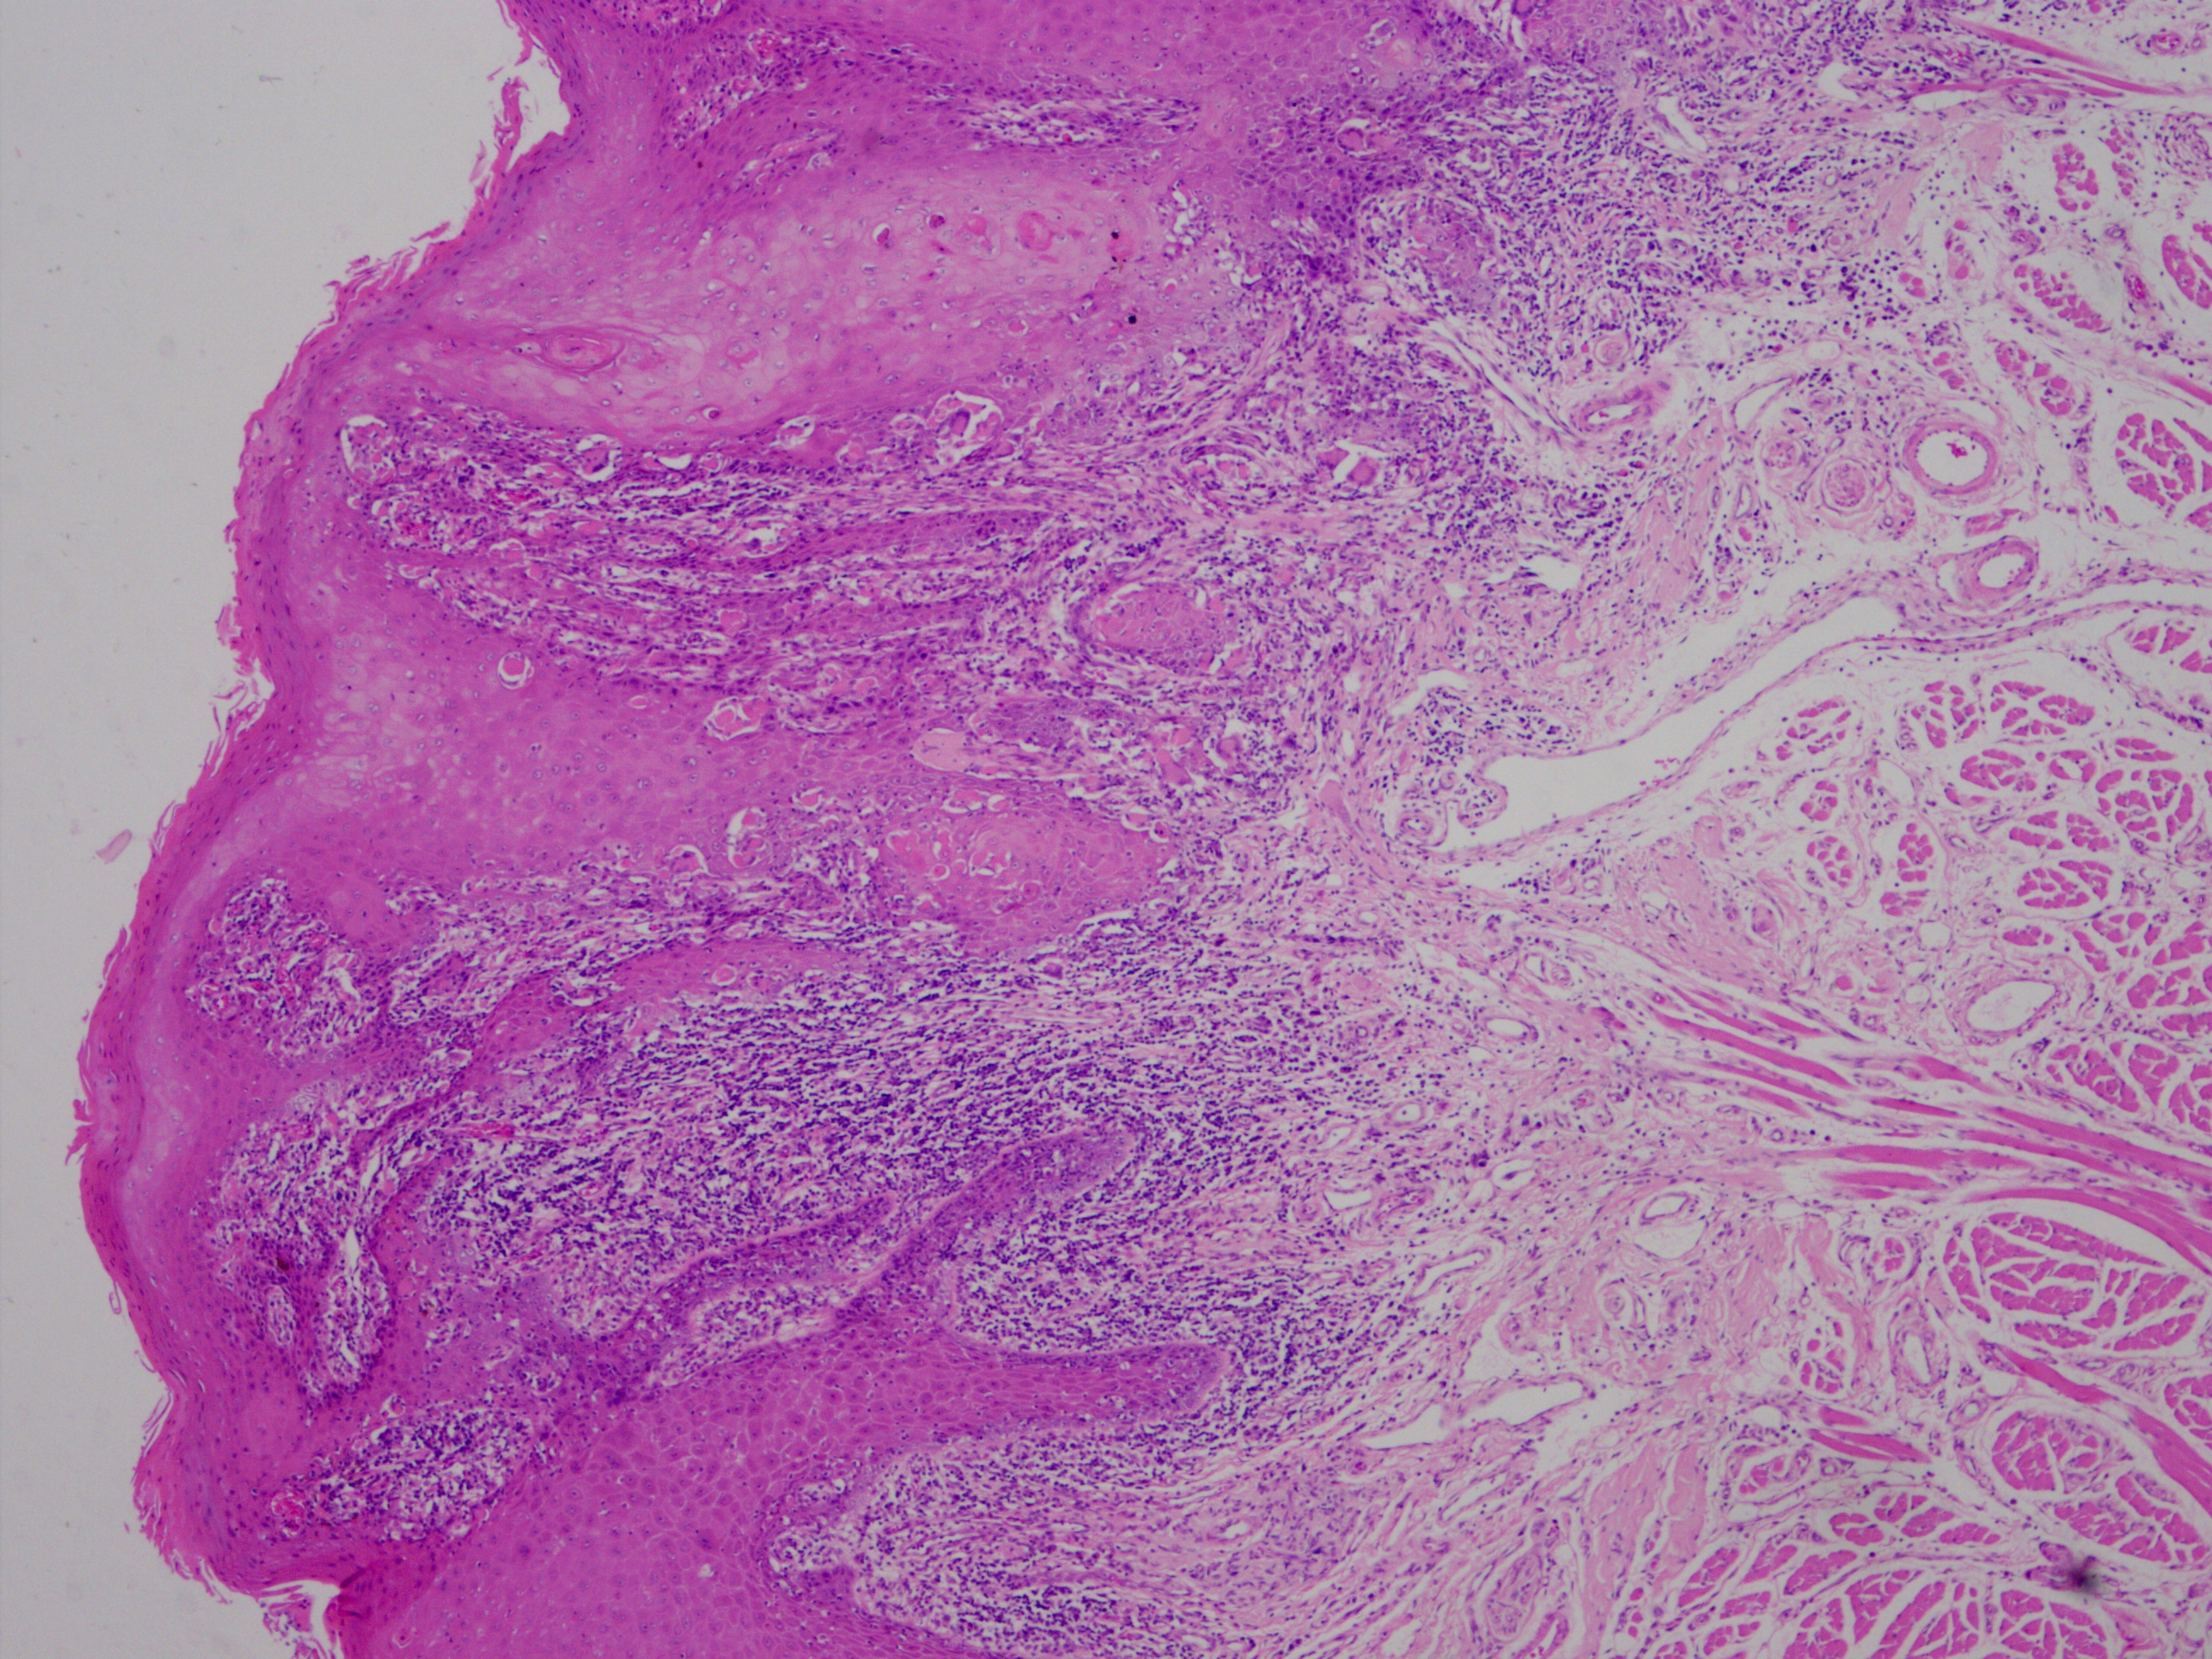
(H&E, original magnification x40)
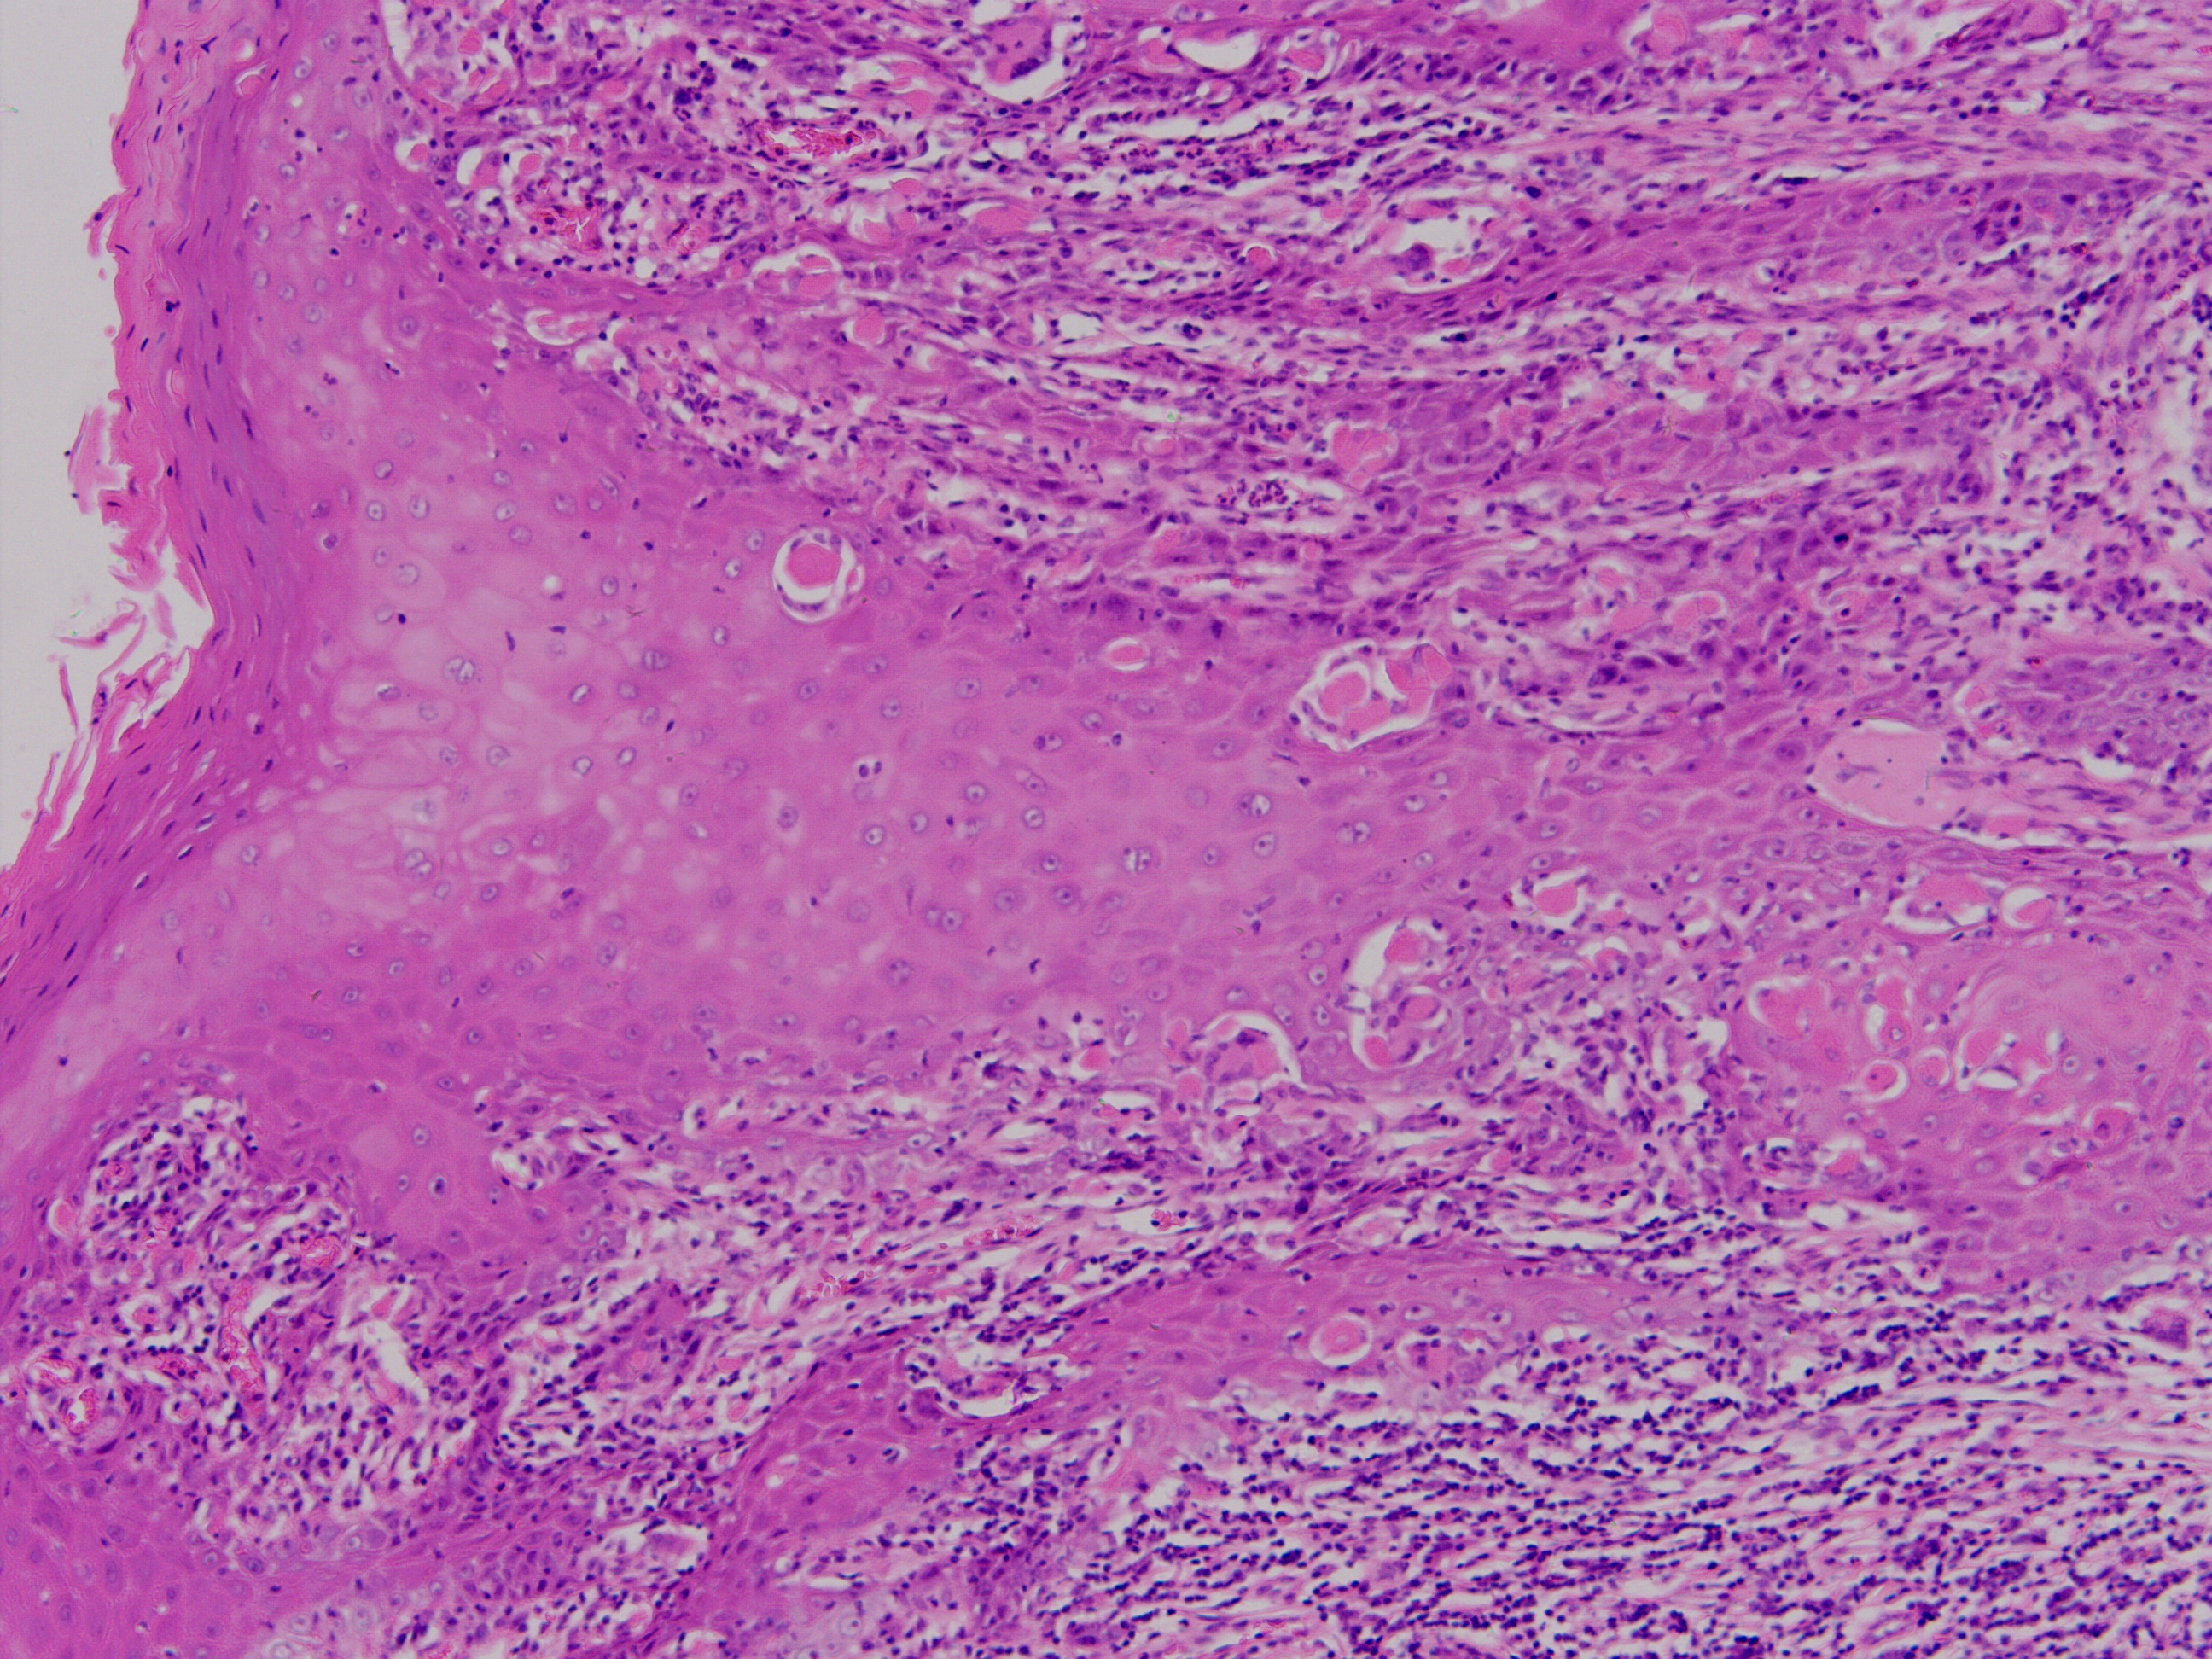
(H&E, original magnification x100)
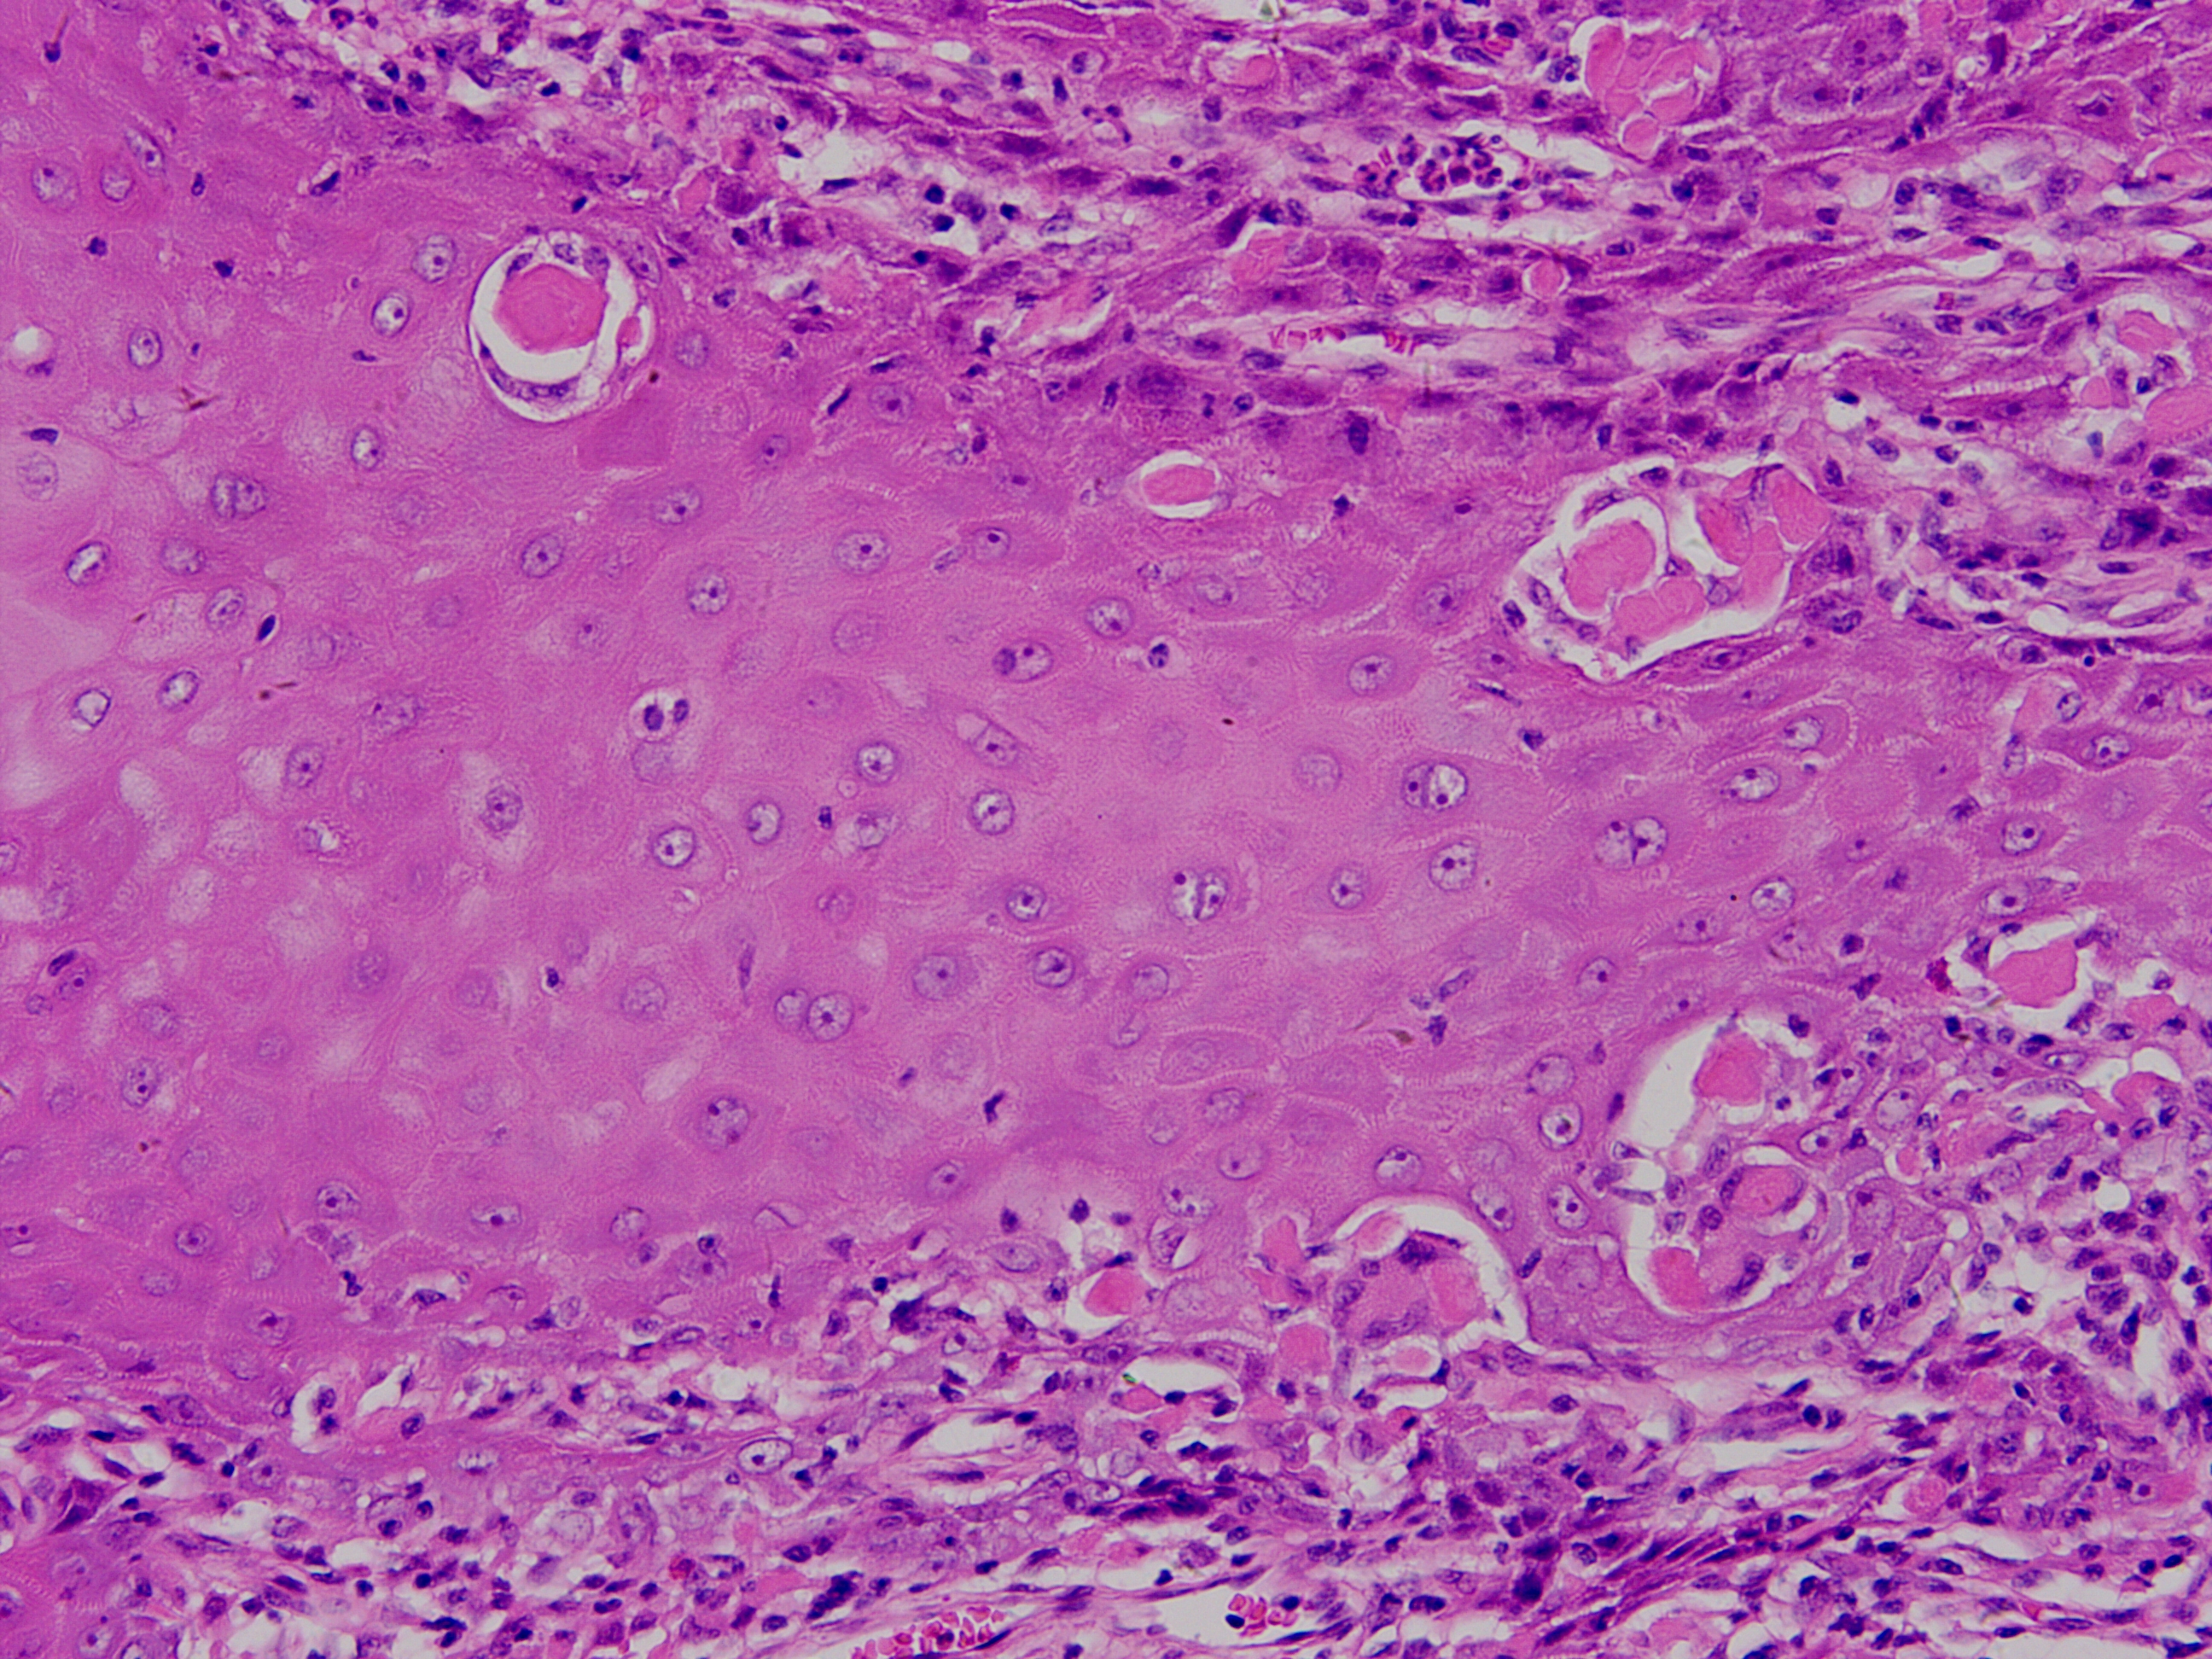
(H&E, original magnification x200)
Paraffin section from the tongue, H&E: three microscope photos from the lesion.
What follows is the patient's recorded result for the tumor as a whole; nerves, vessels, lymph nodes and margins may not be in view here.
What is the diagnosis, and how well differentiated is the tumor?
Squamous cell carcinoma (SCC), well differentiated.
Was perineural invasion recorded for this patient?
No.
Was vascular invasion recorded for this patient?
No, none was recorded.
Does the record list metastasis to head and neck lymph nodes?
No.
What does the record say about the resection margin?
Negative.